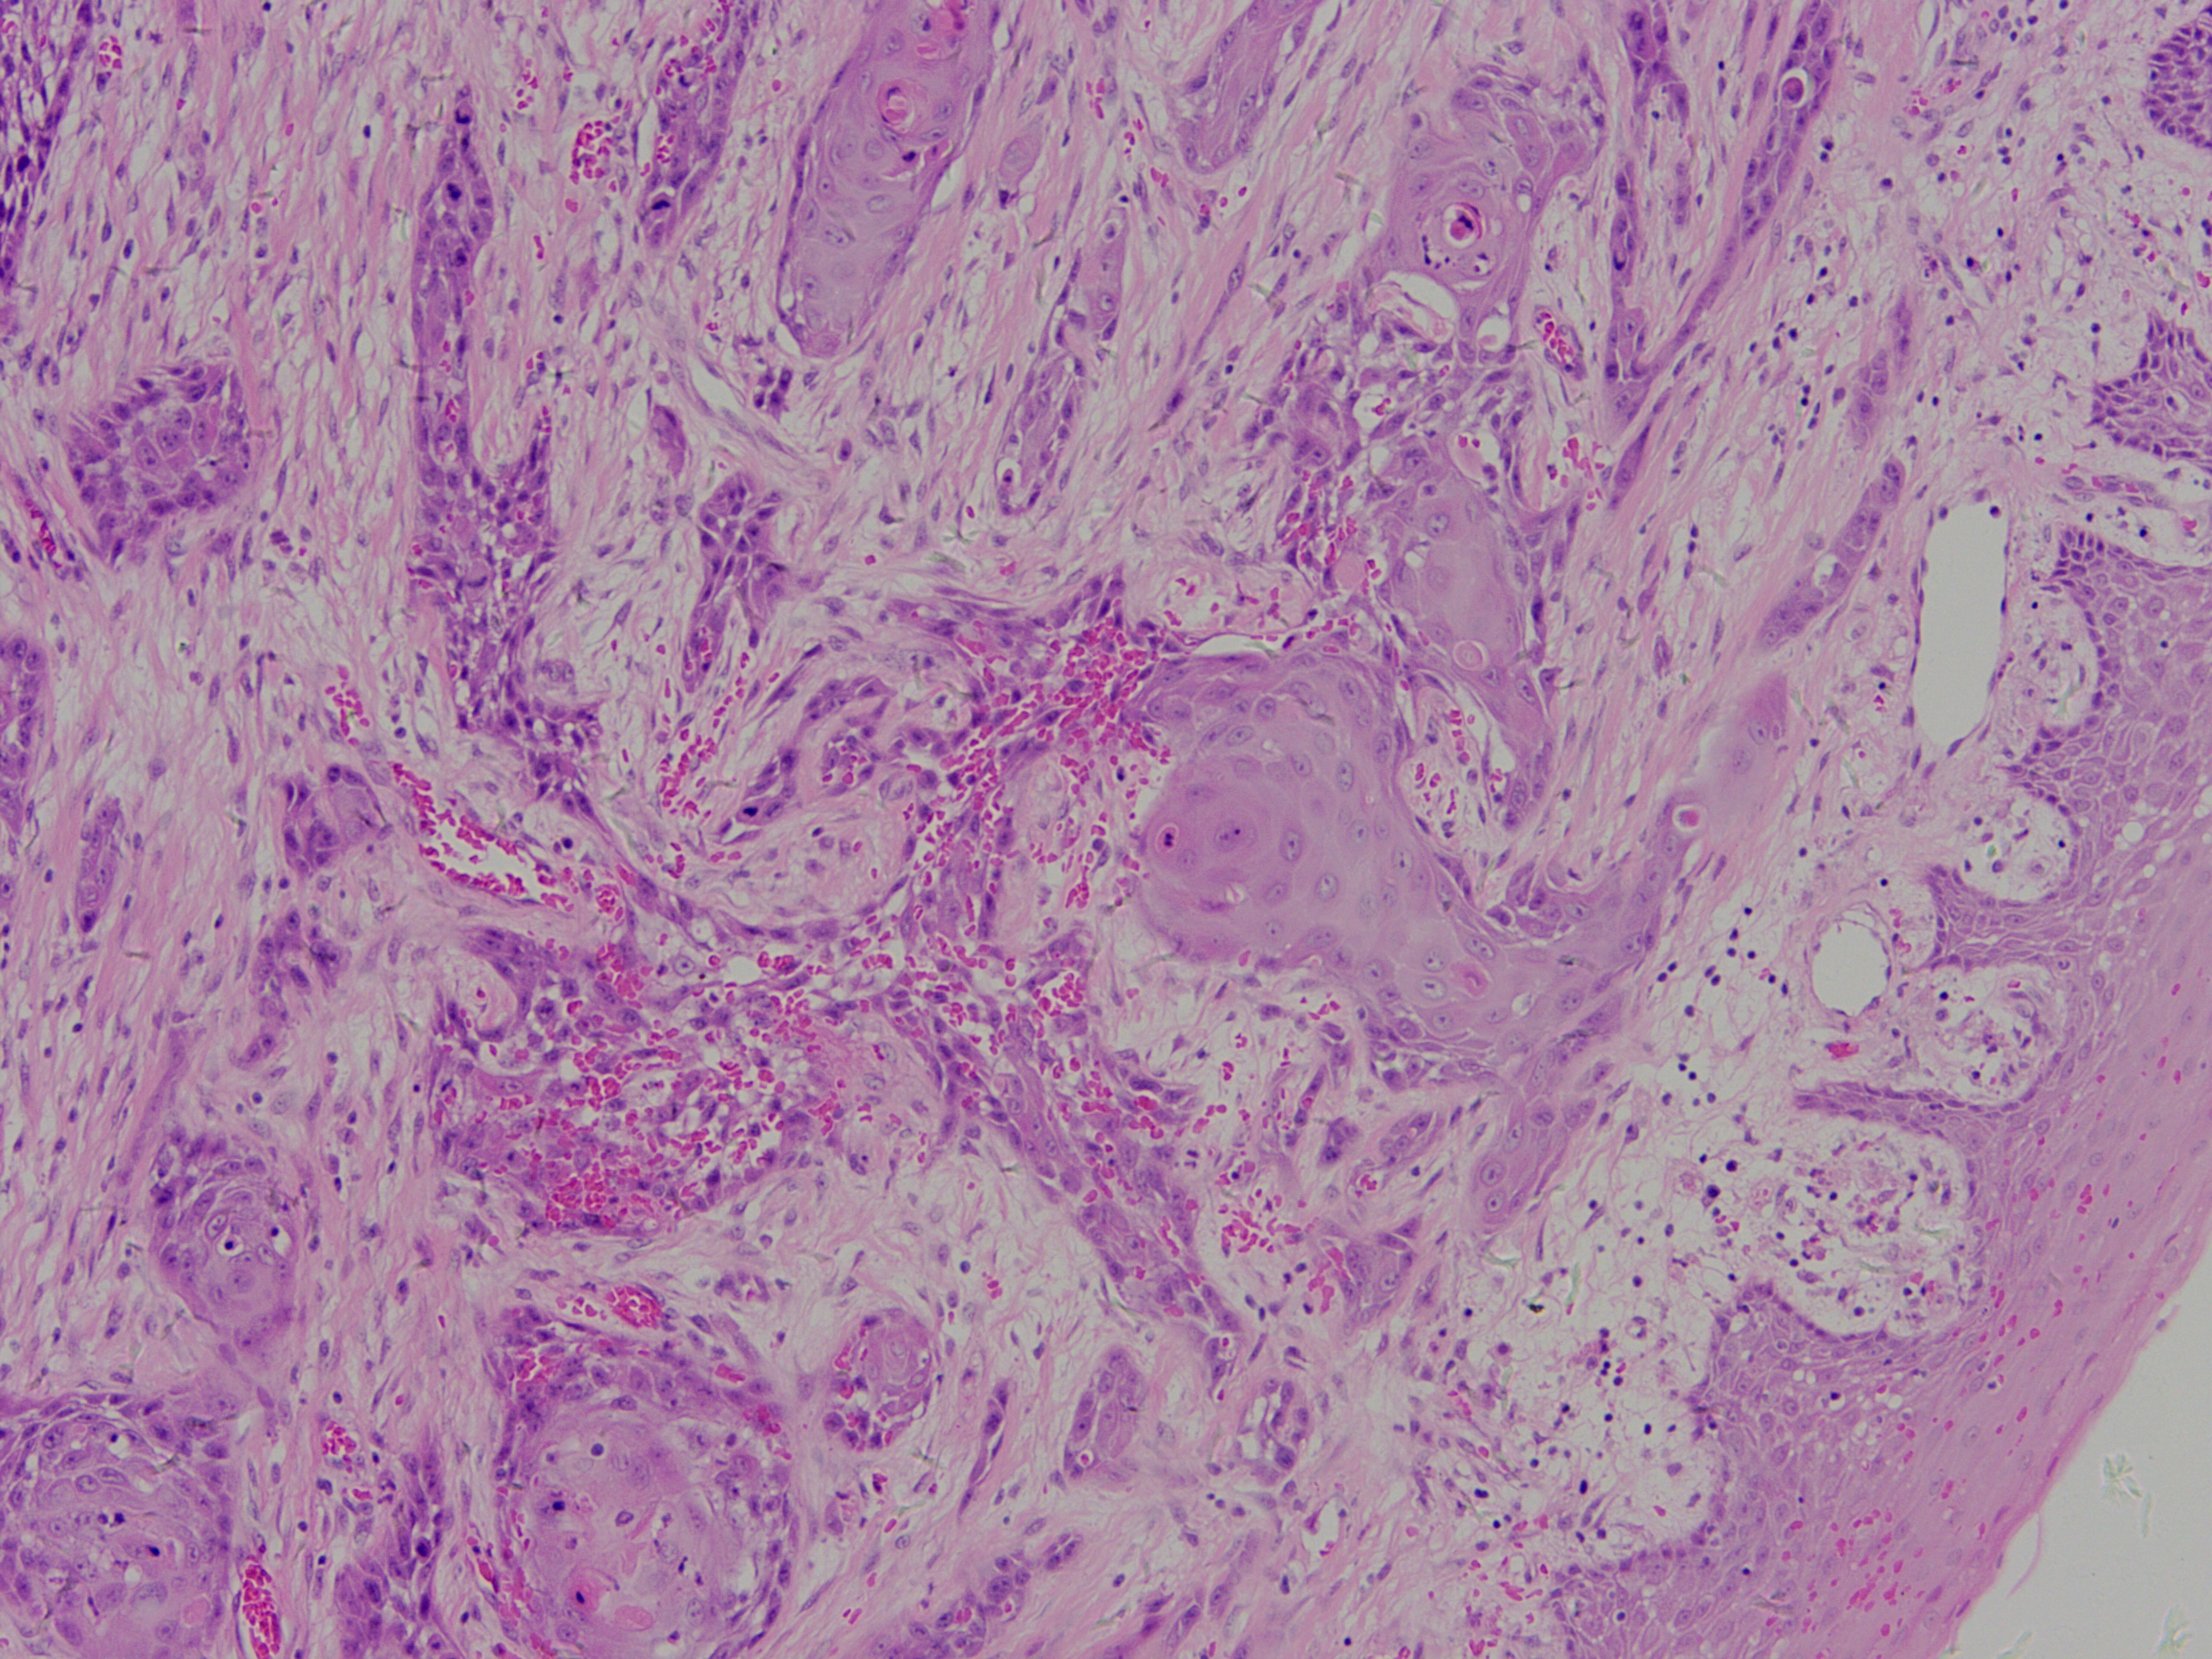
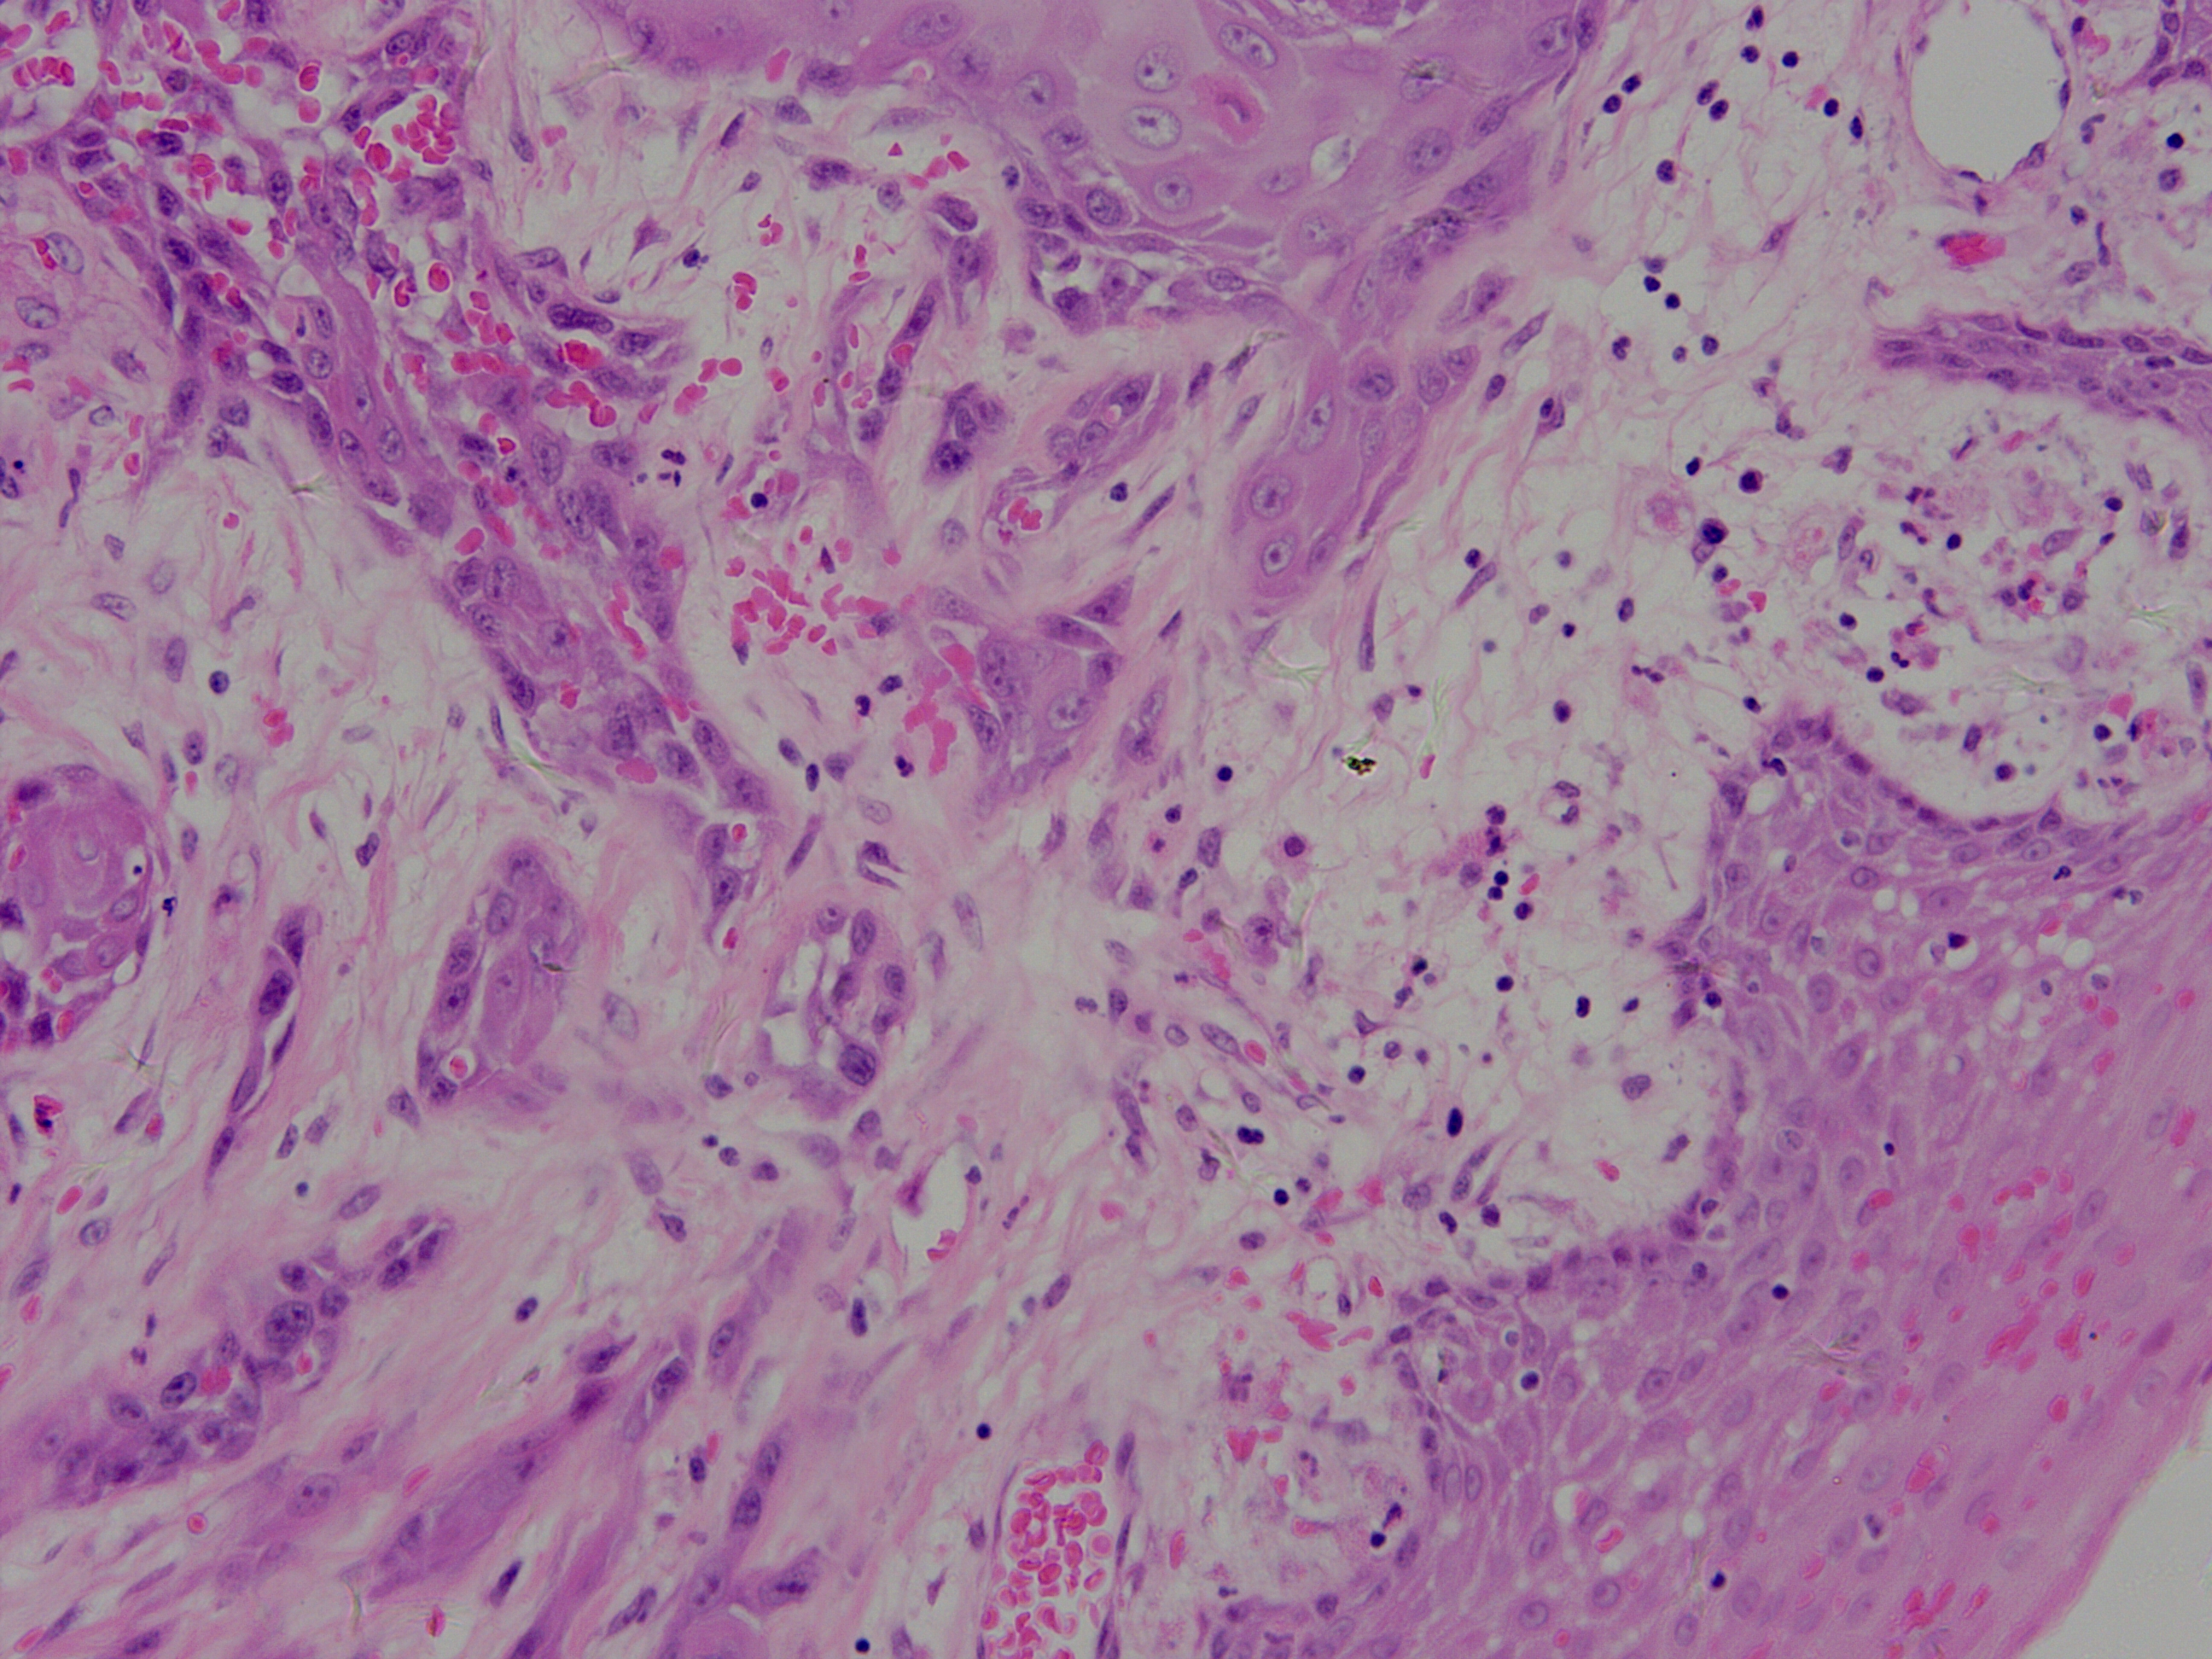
Histology of a lesion of the gingiva or jaw (H&E). The pathologist photographed the lesion.
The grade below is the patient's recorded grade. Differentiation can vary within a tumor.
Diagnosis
Squamous cell carcinoma (SCC), moderately differentiated.